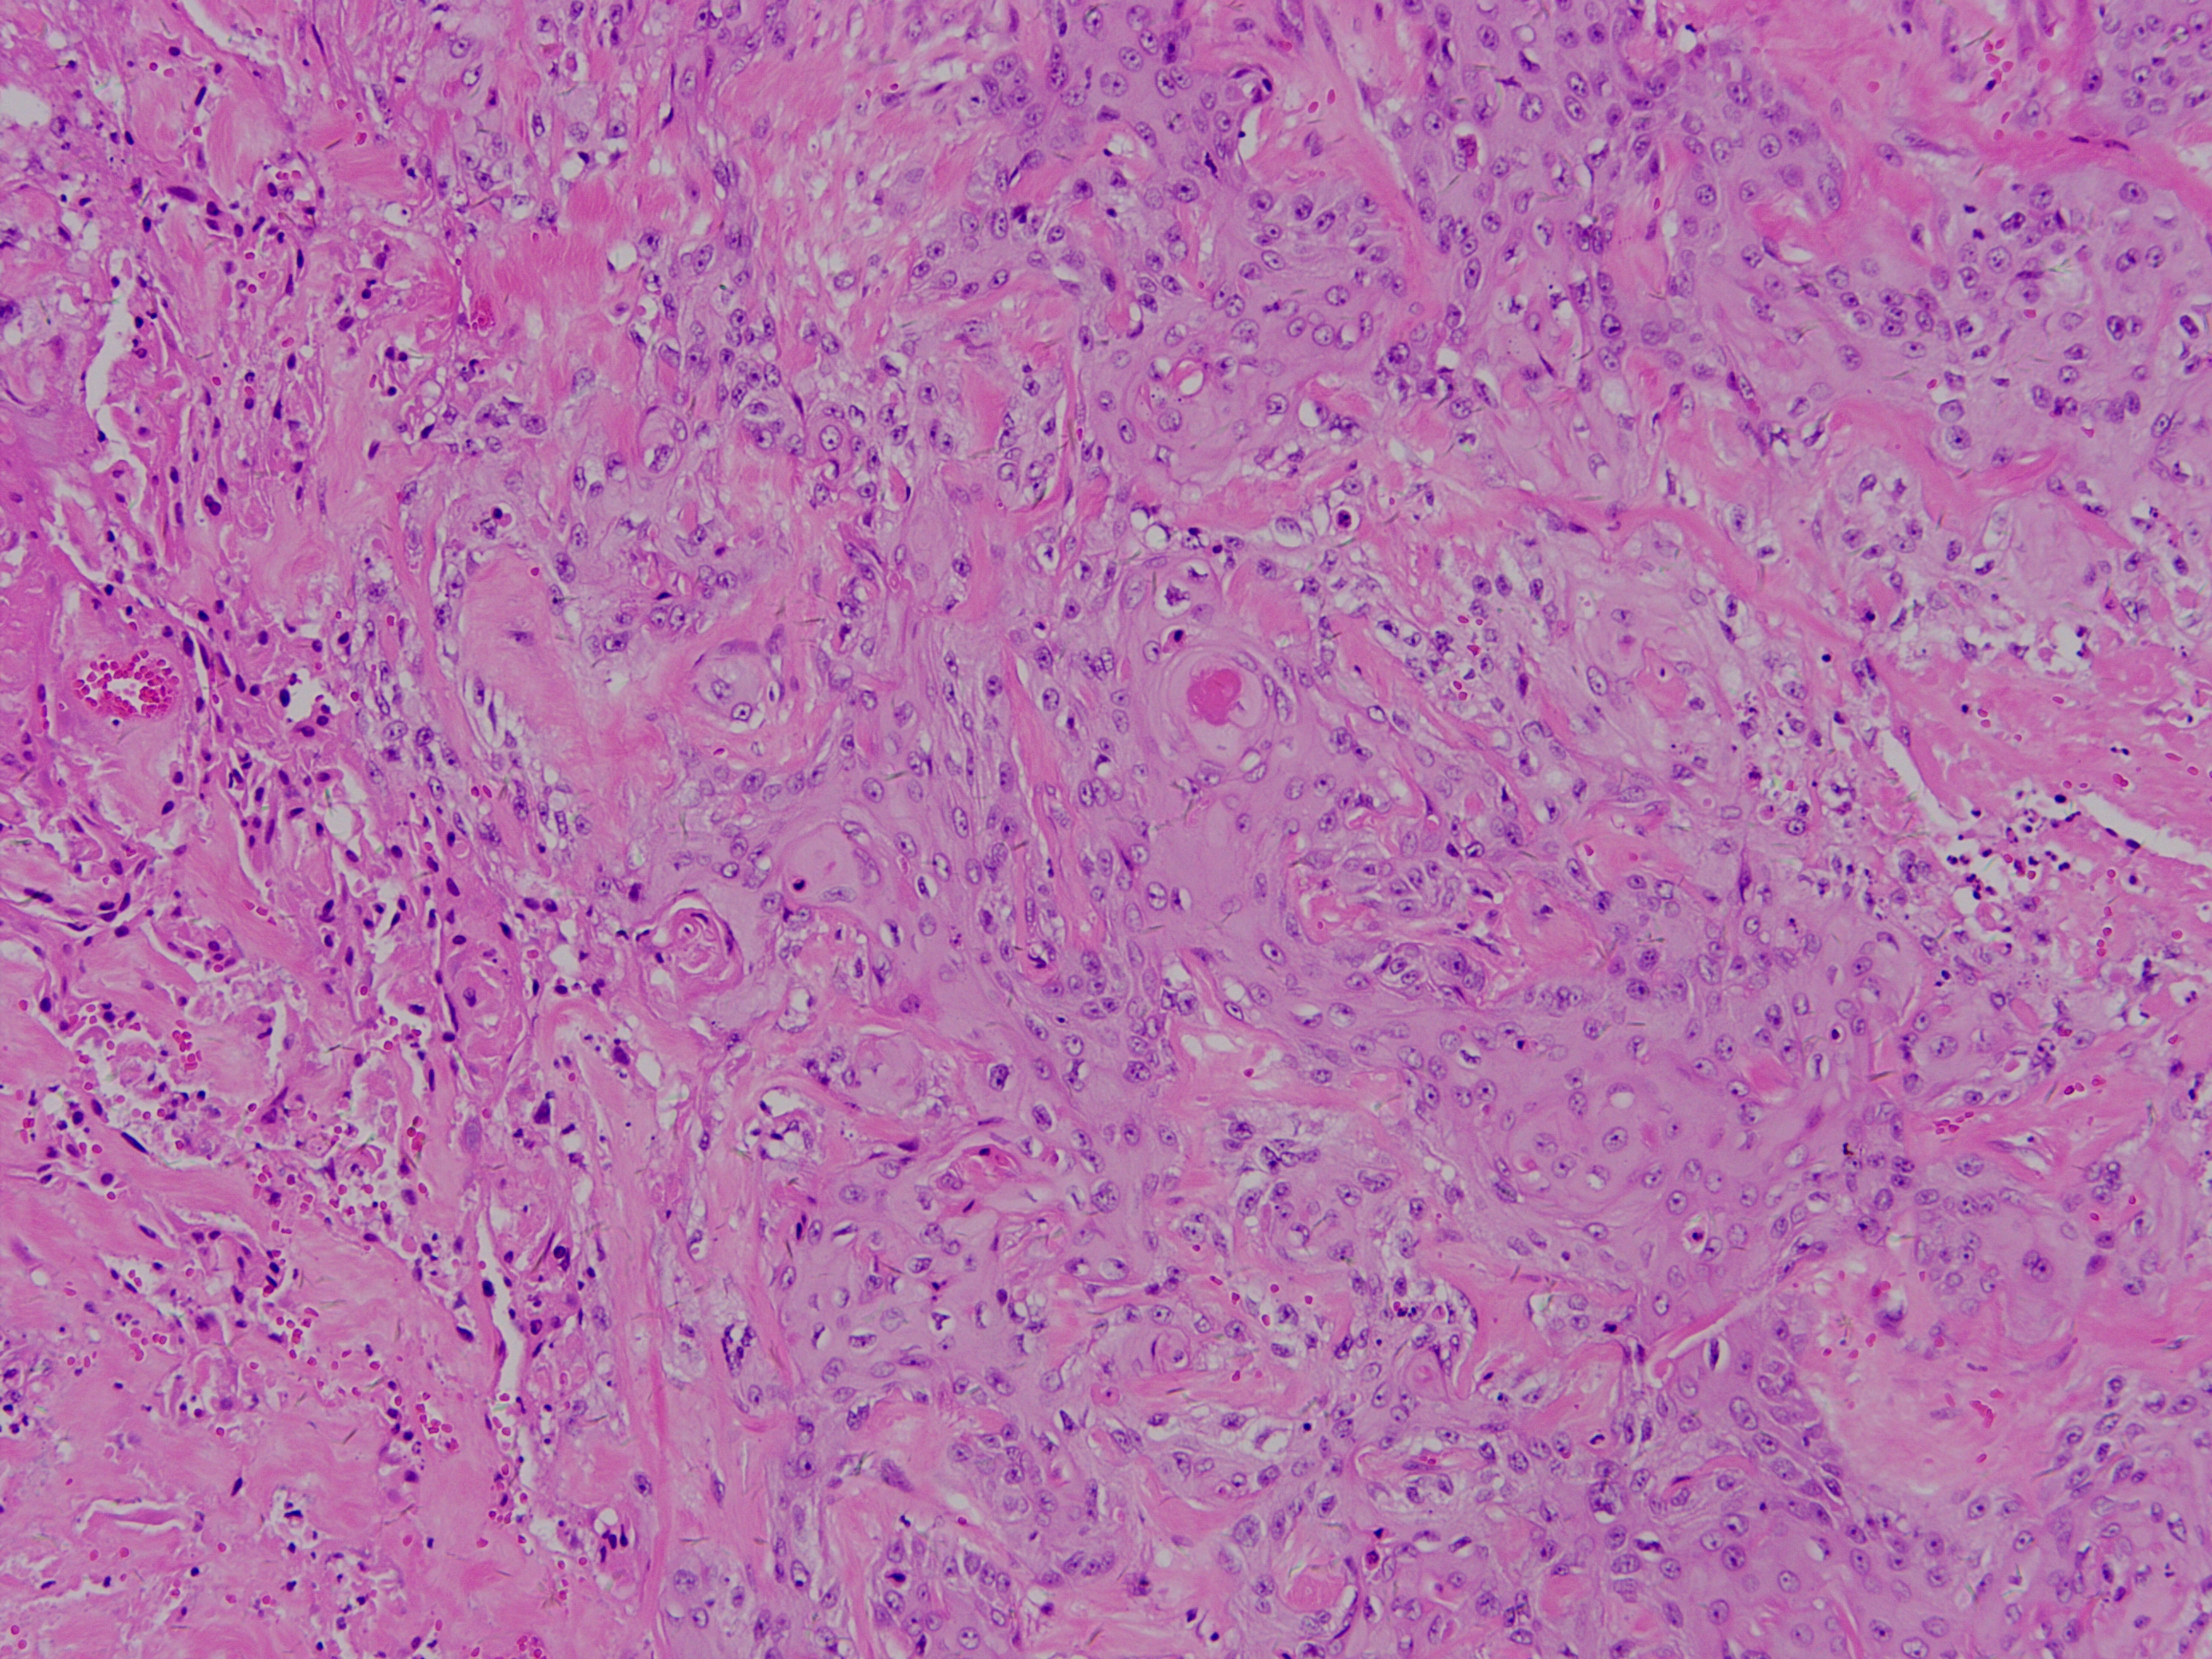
Image 1: H&E stain, ×100.
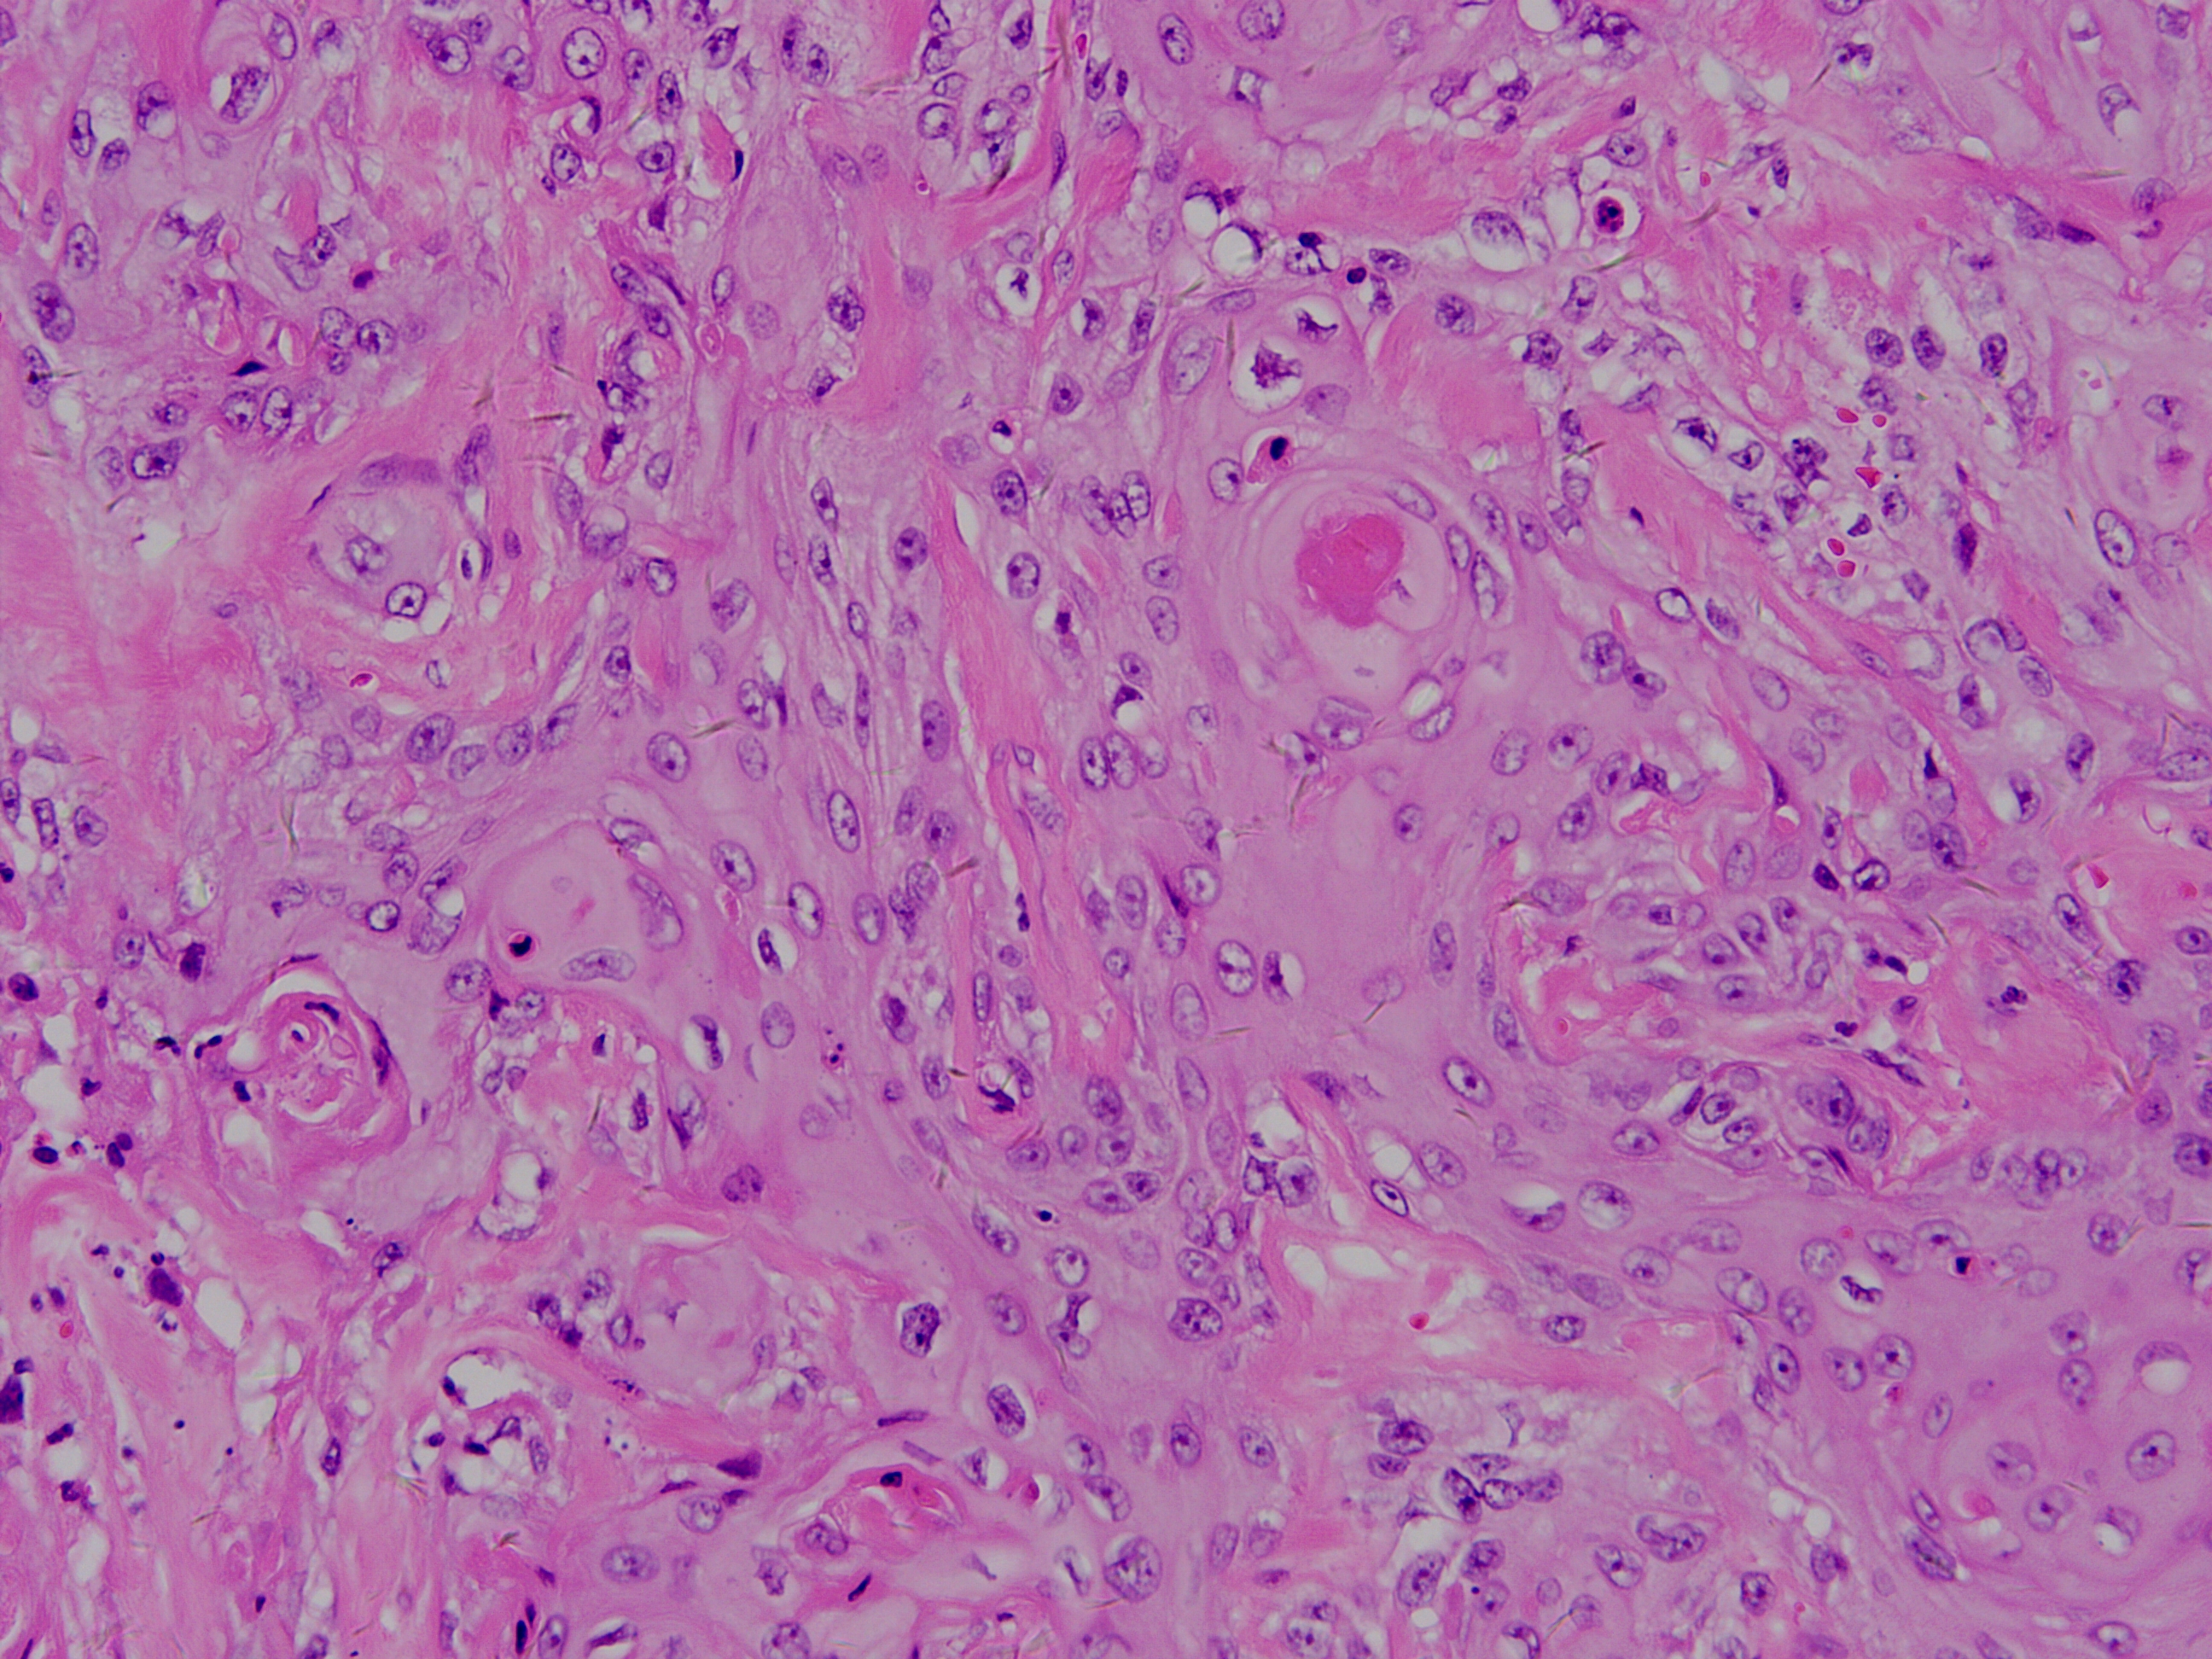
Image 2: H&E stain, ×200.
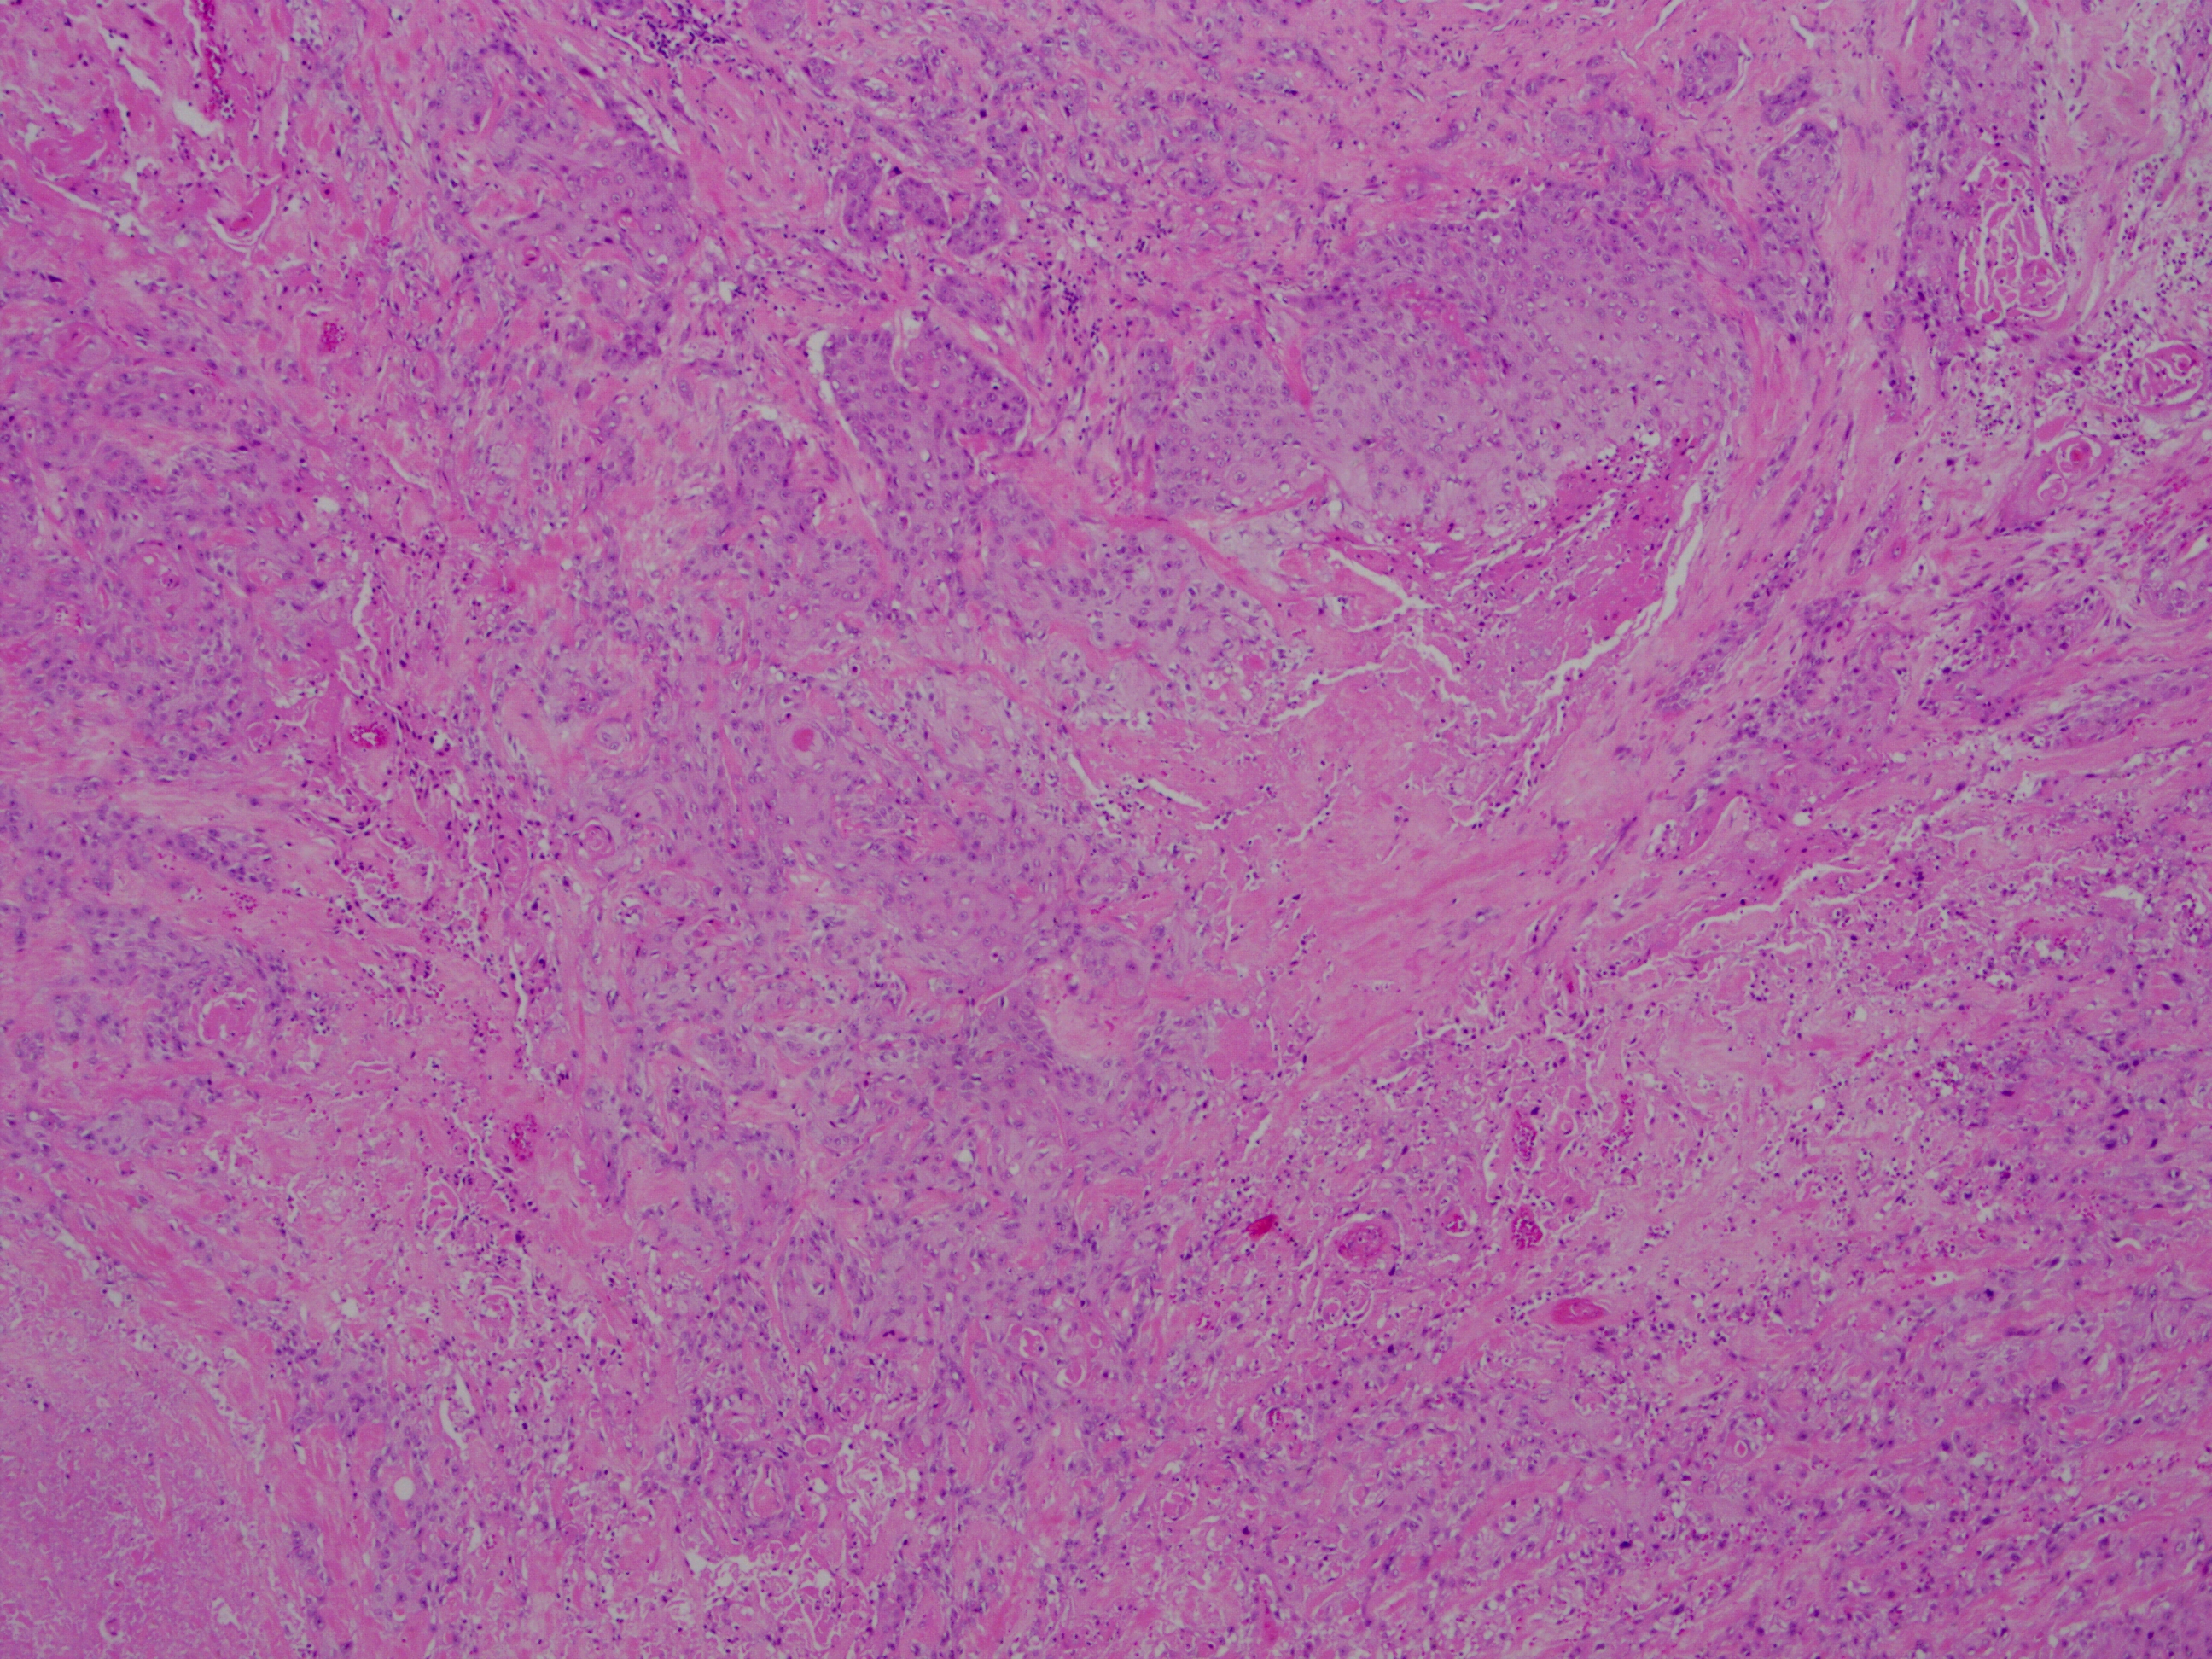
Image 3: H&E stain, ×40.
Three microscope photos: a lesion removed from the gingiva or jaw, stained with H&E, showing the tumor core.
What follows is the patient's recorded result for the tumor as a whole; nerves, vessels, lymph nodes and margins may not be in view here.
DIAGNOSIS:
Squamous cell carcinoma, moderately differentiated.
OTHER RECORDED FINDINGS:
The record also documents perineural invasion and lymph node metastasis. There is no record of intravascular tumor emboli. The resection margin was negative.